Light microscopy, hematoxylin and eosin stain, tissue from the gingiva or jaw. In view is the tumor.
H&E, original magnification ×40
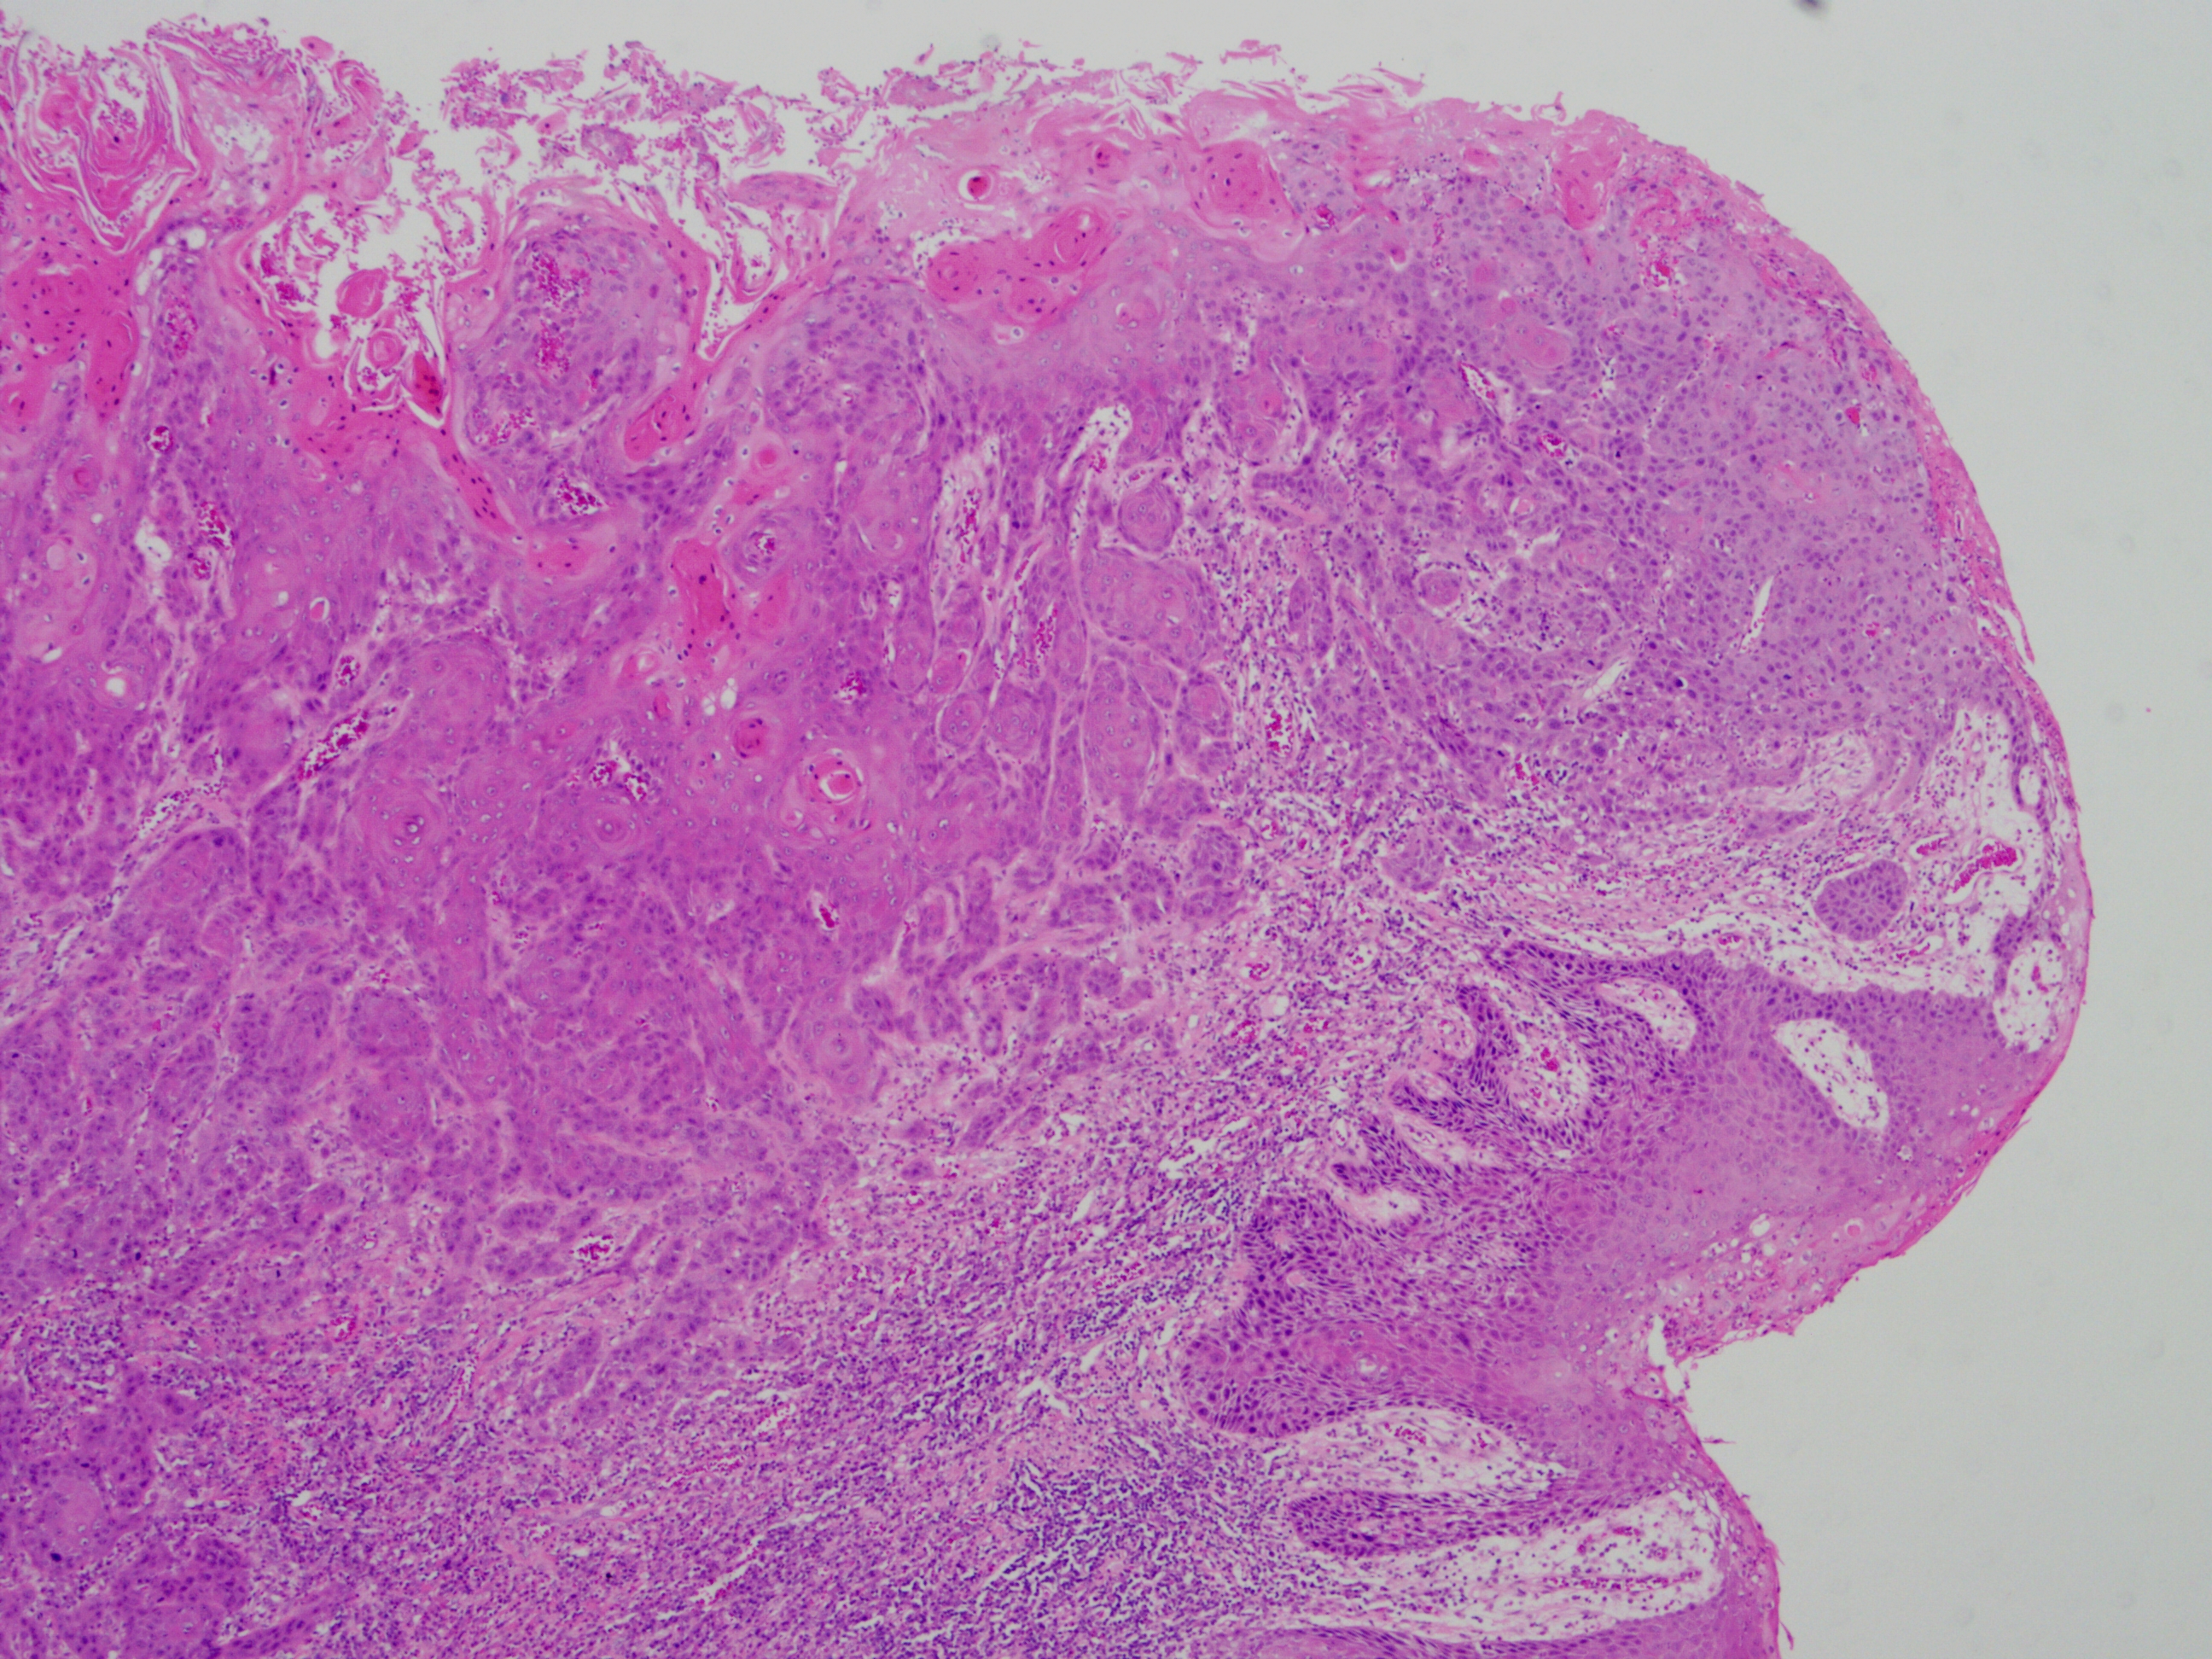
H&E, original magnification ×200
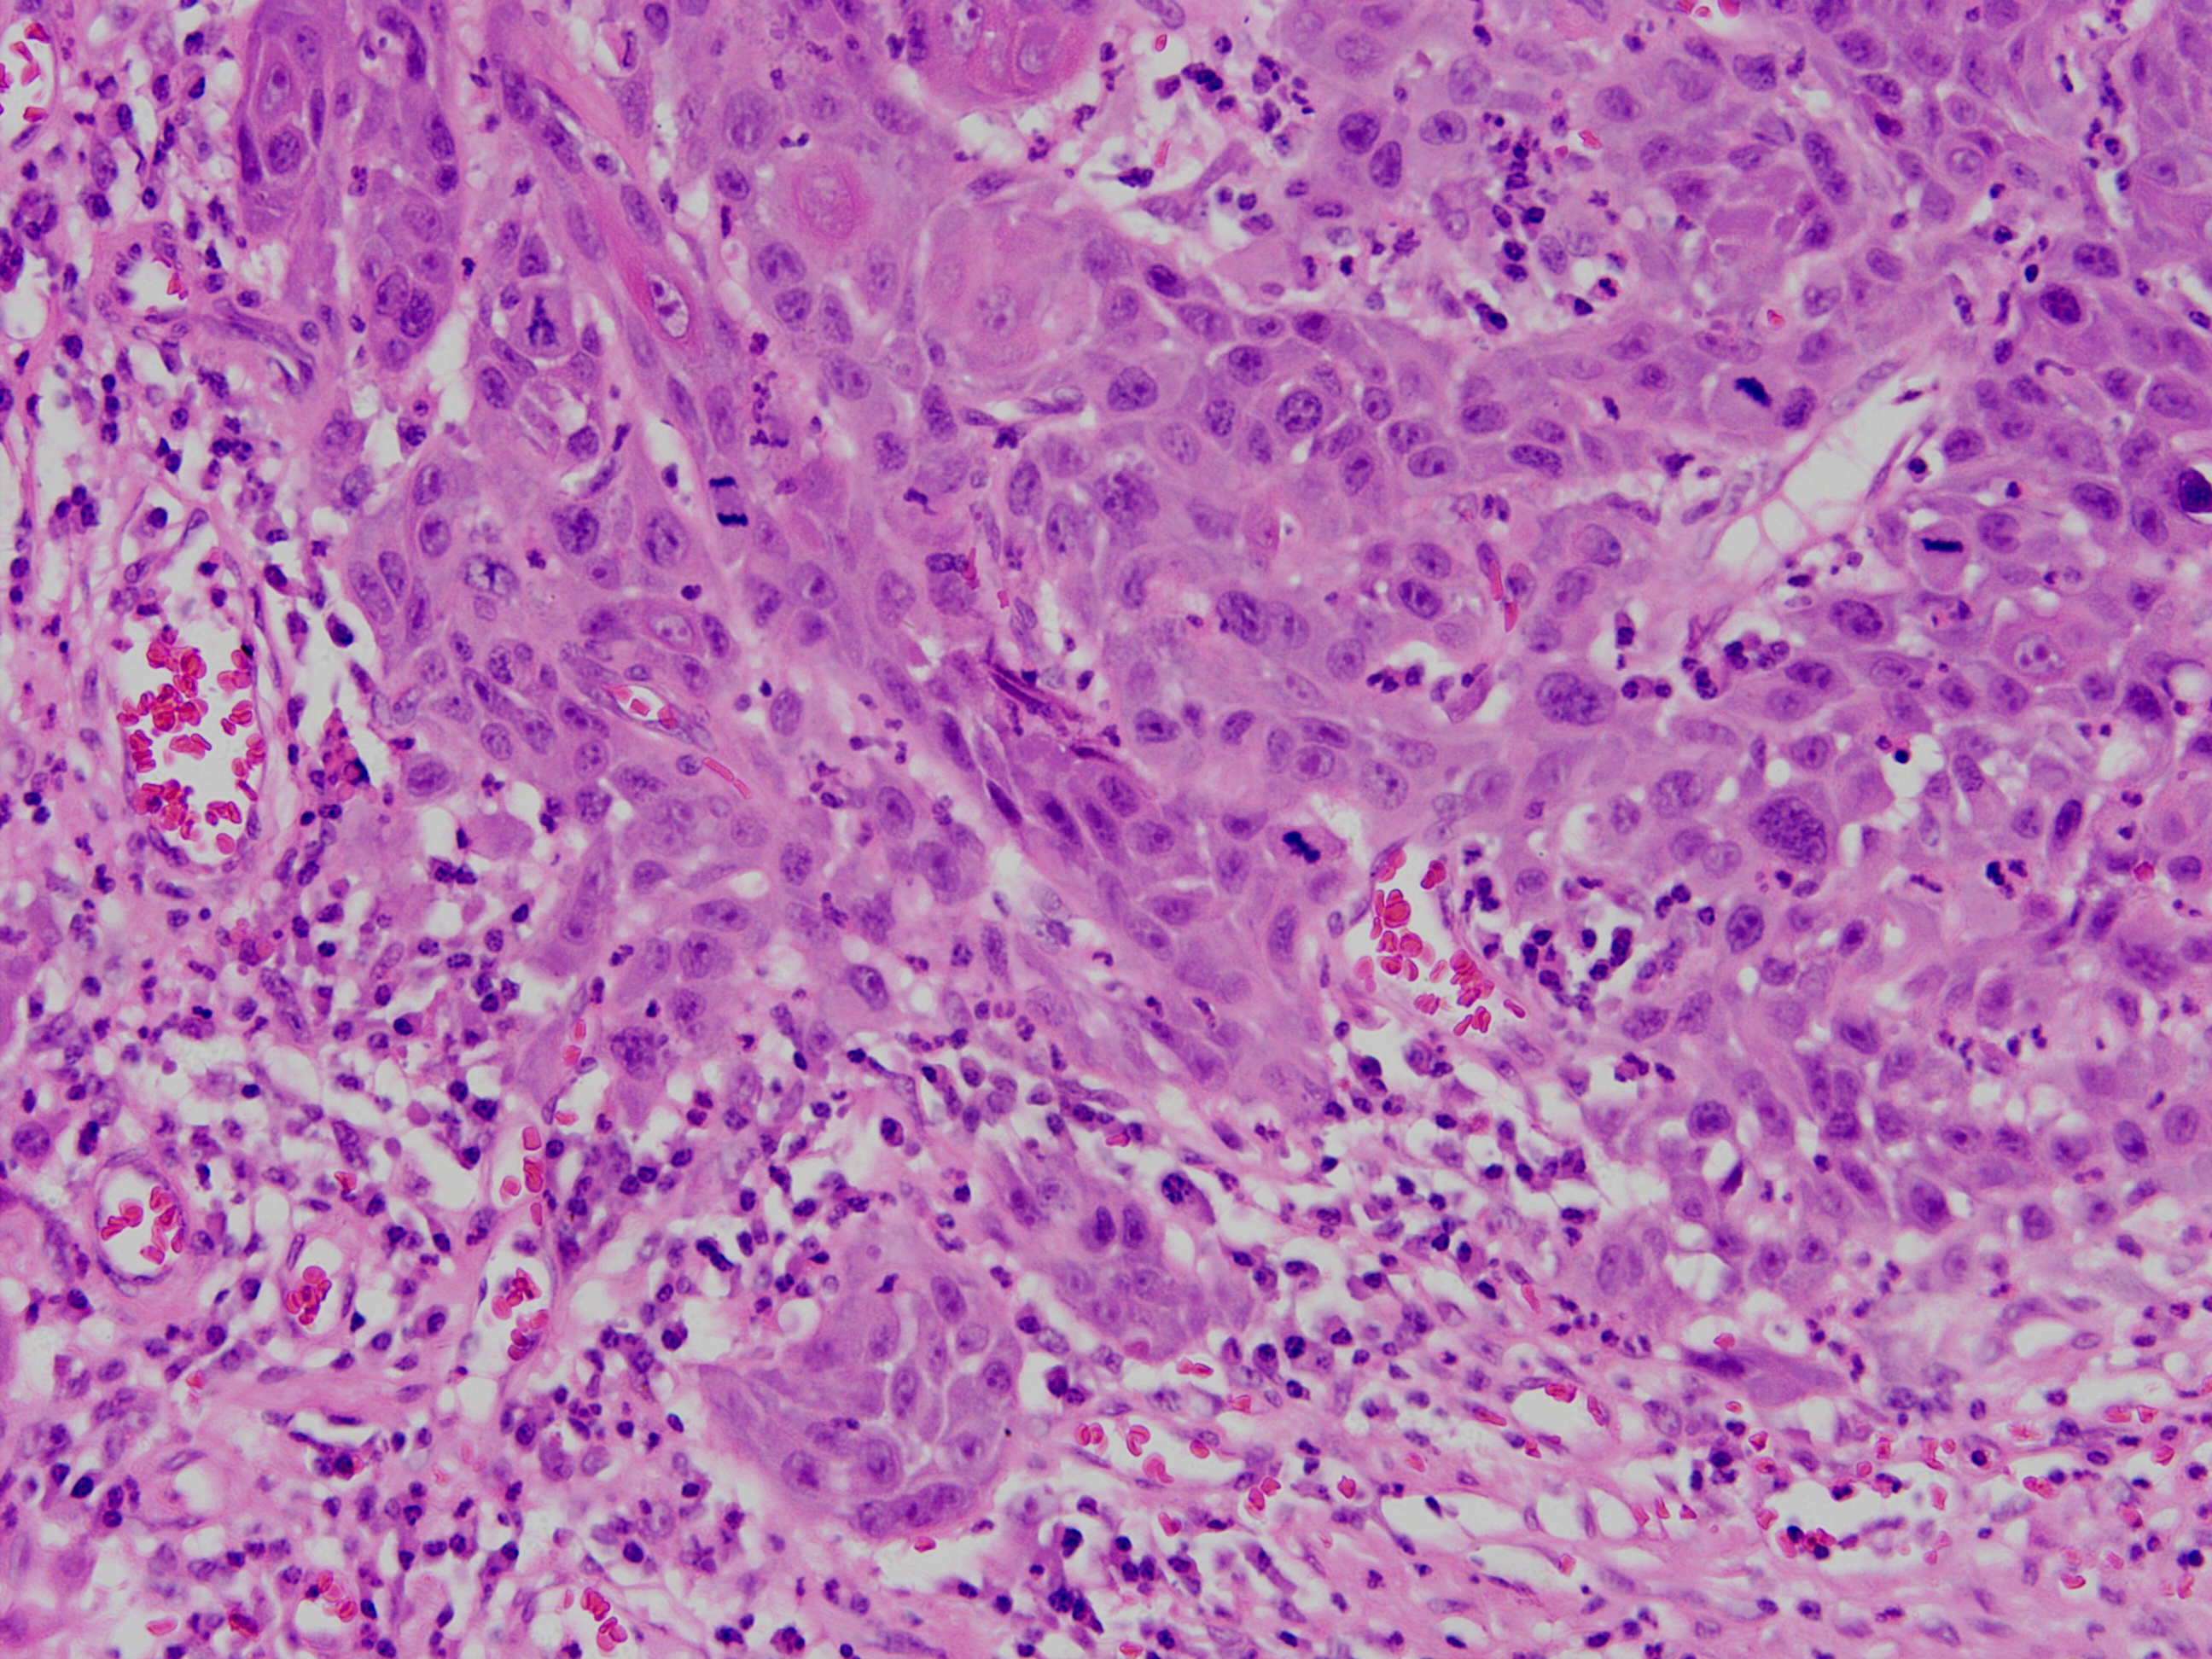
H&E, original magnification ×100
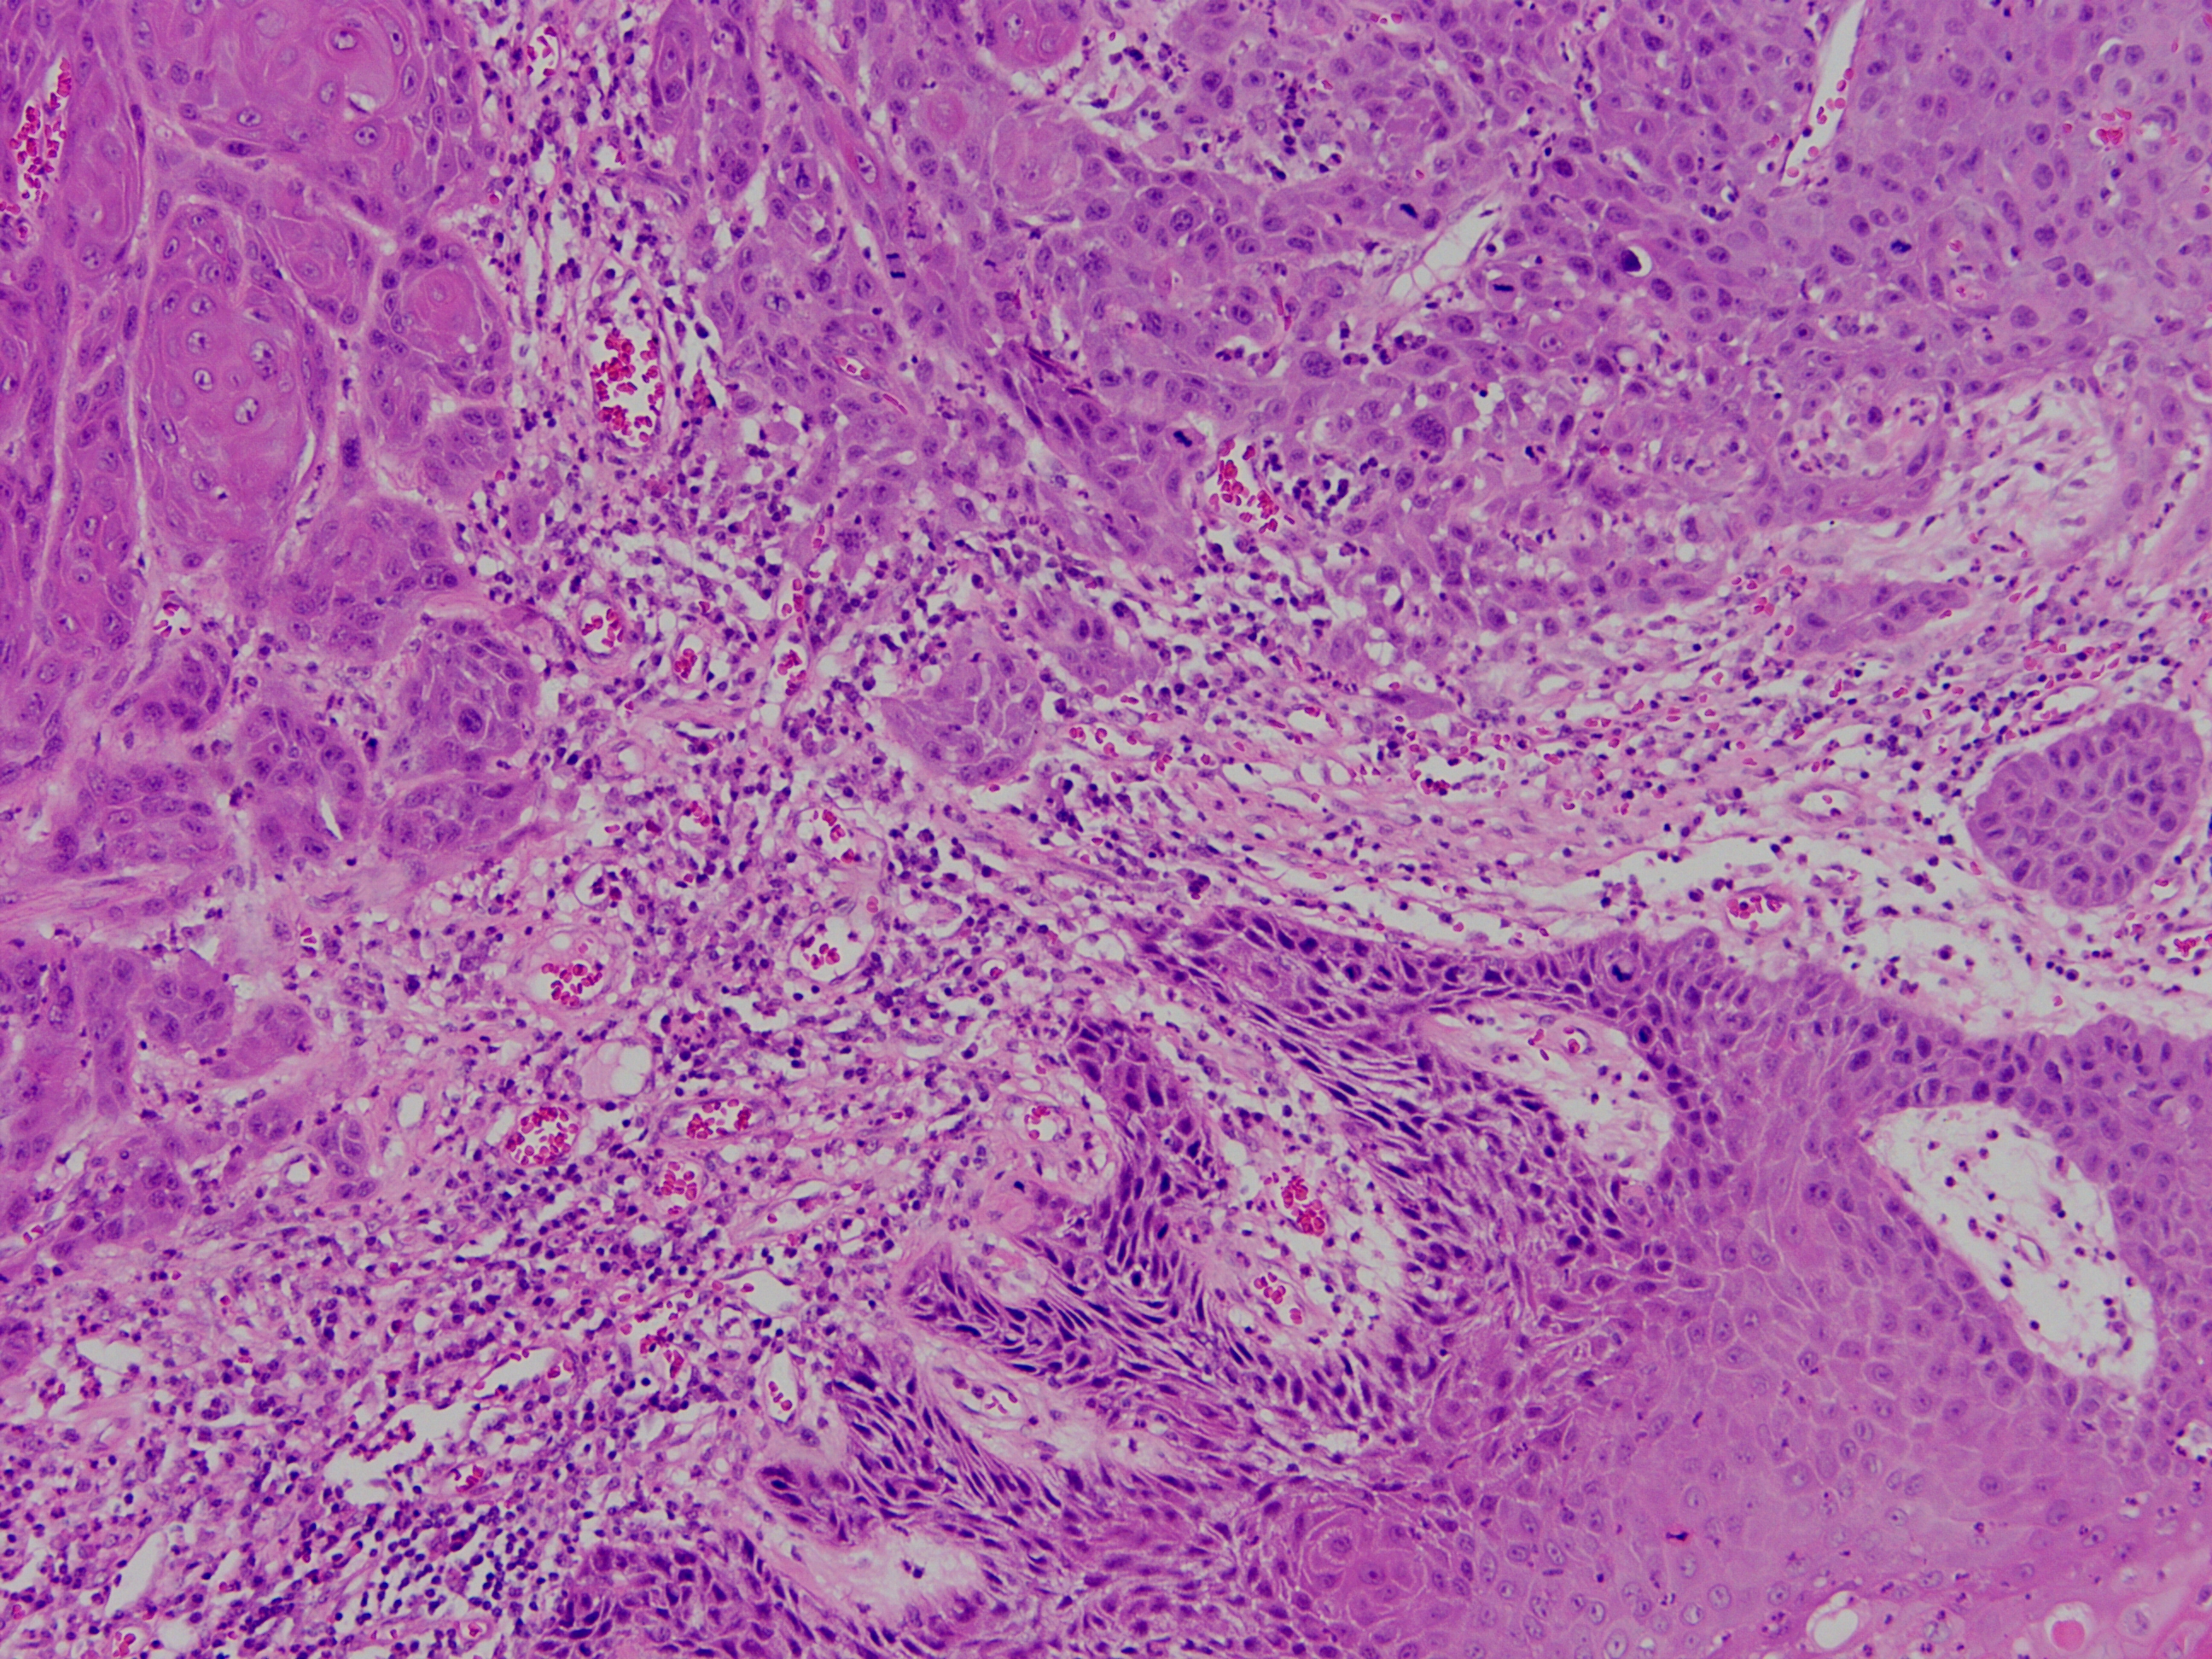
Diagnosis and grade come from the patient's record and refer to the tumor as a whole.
The diagnosis is squamous cell carcinoma, moderately differentiated.